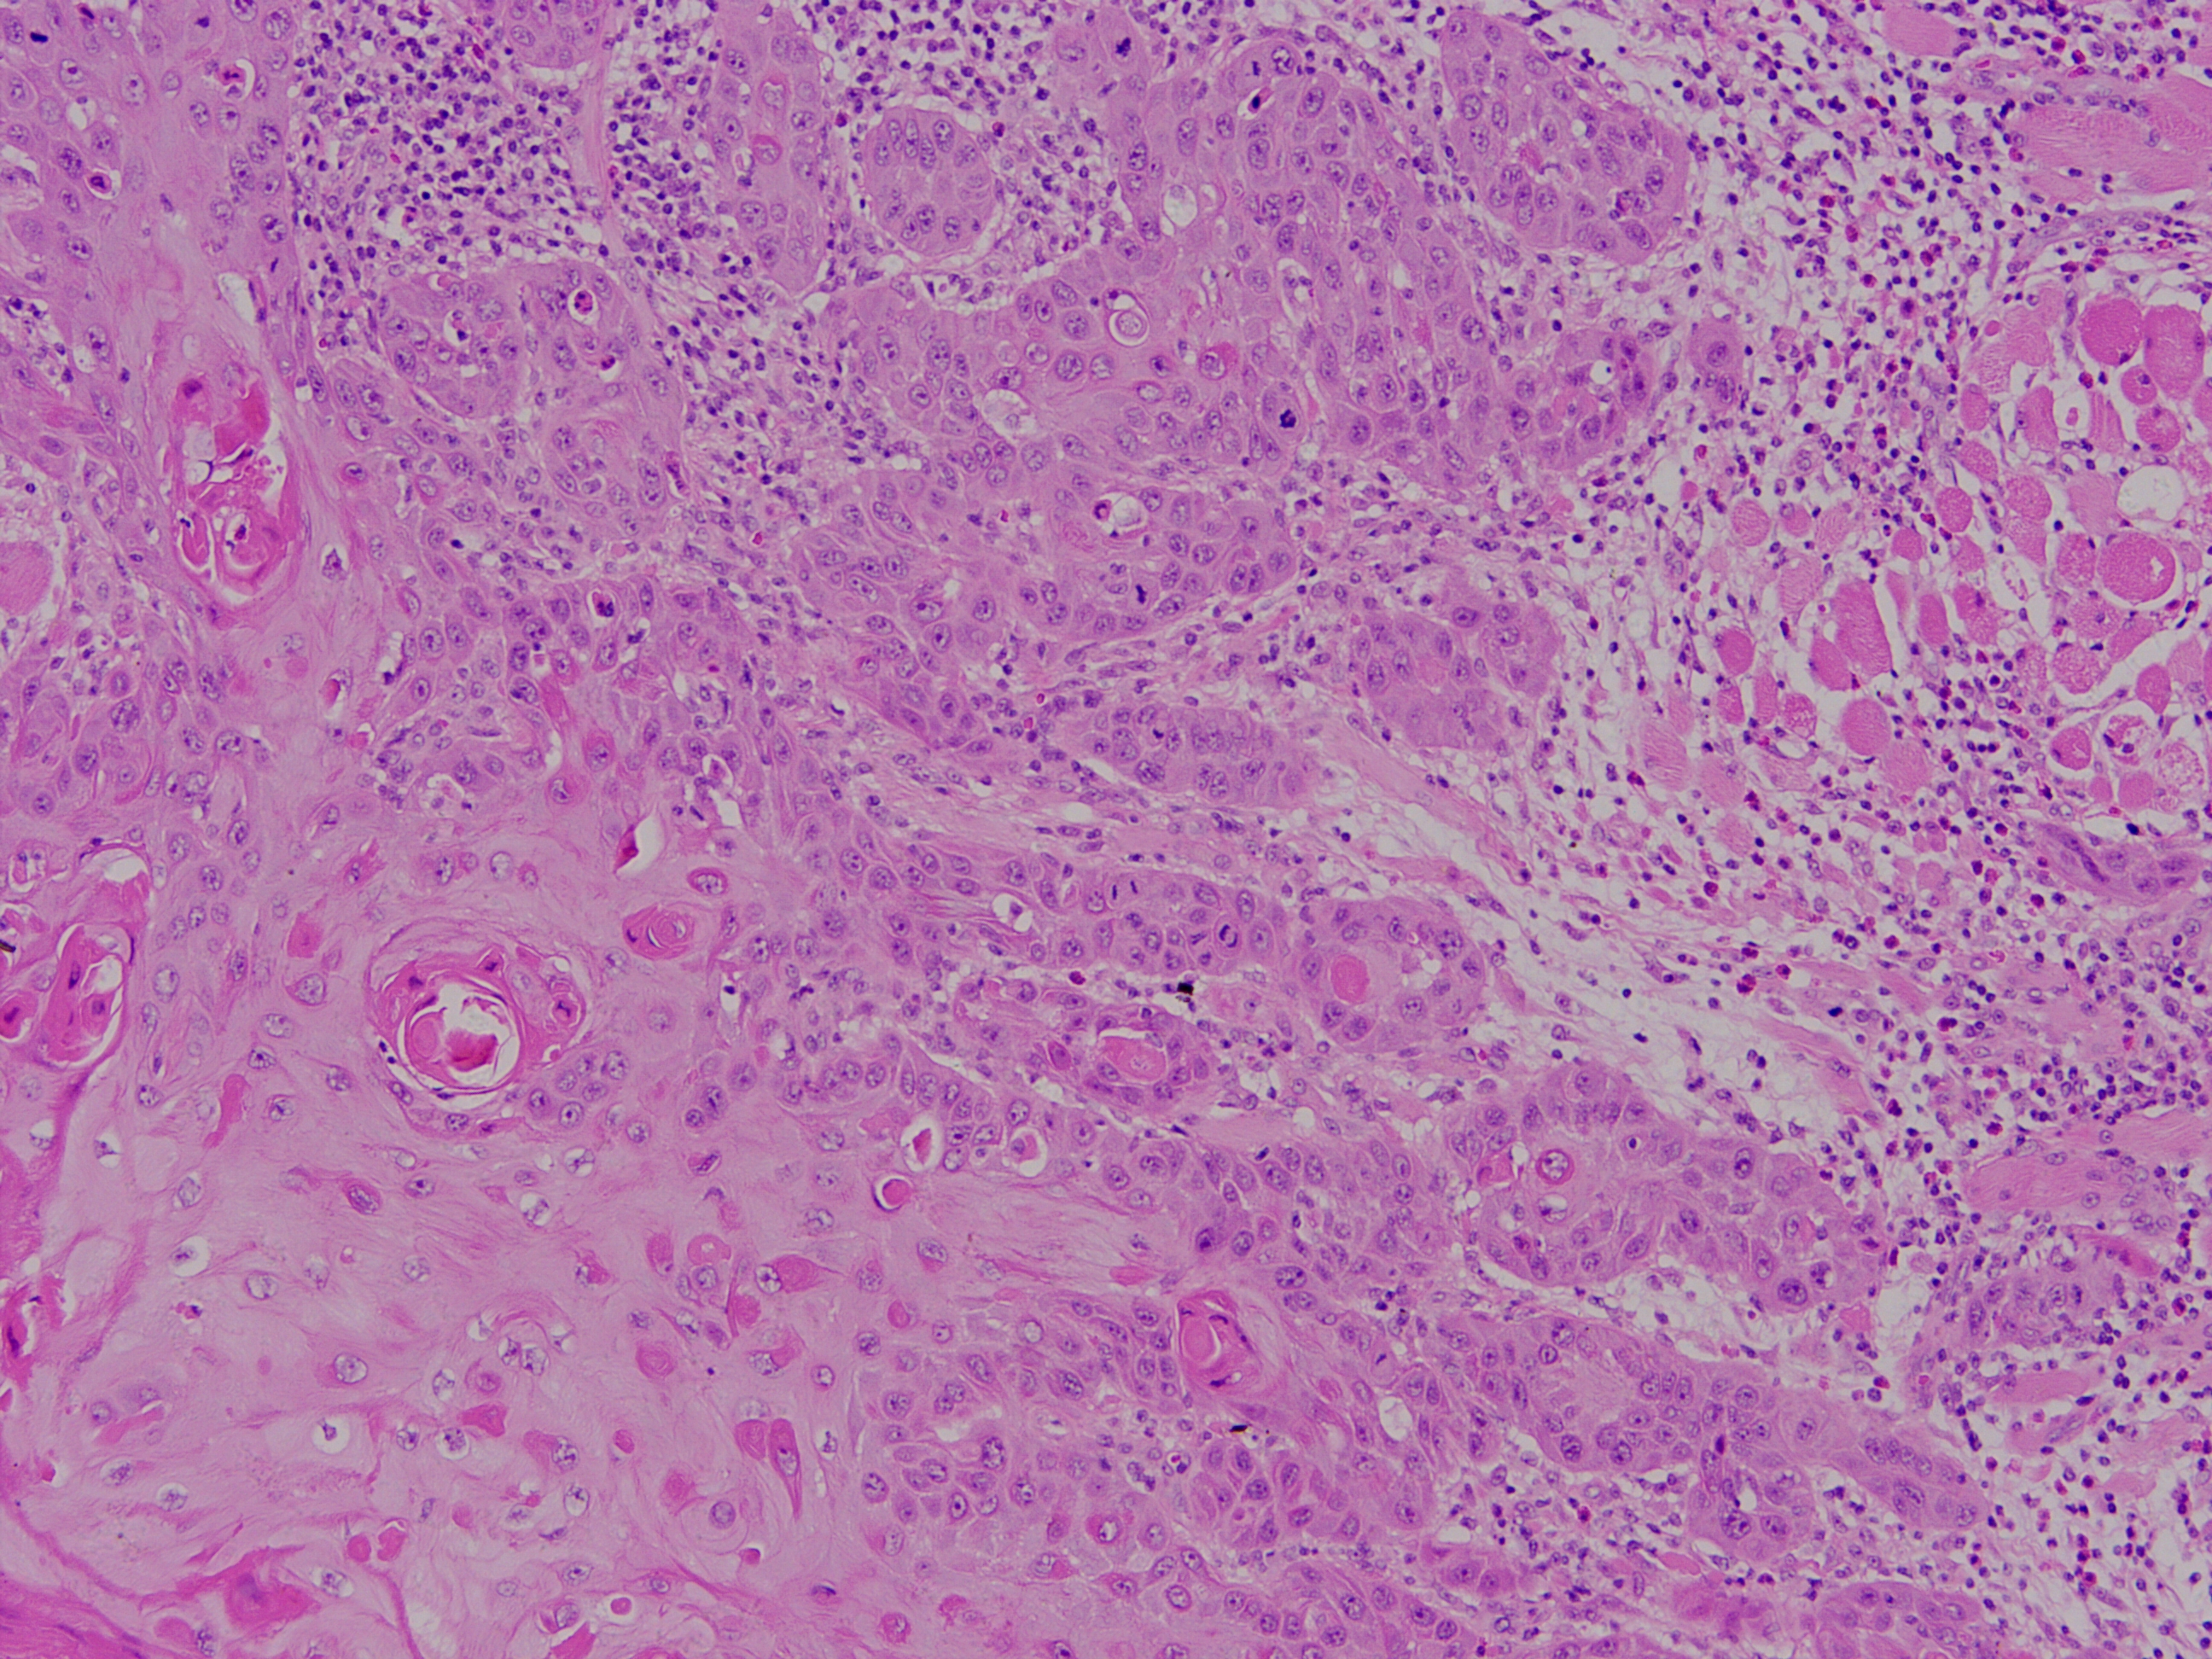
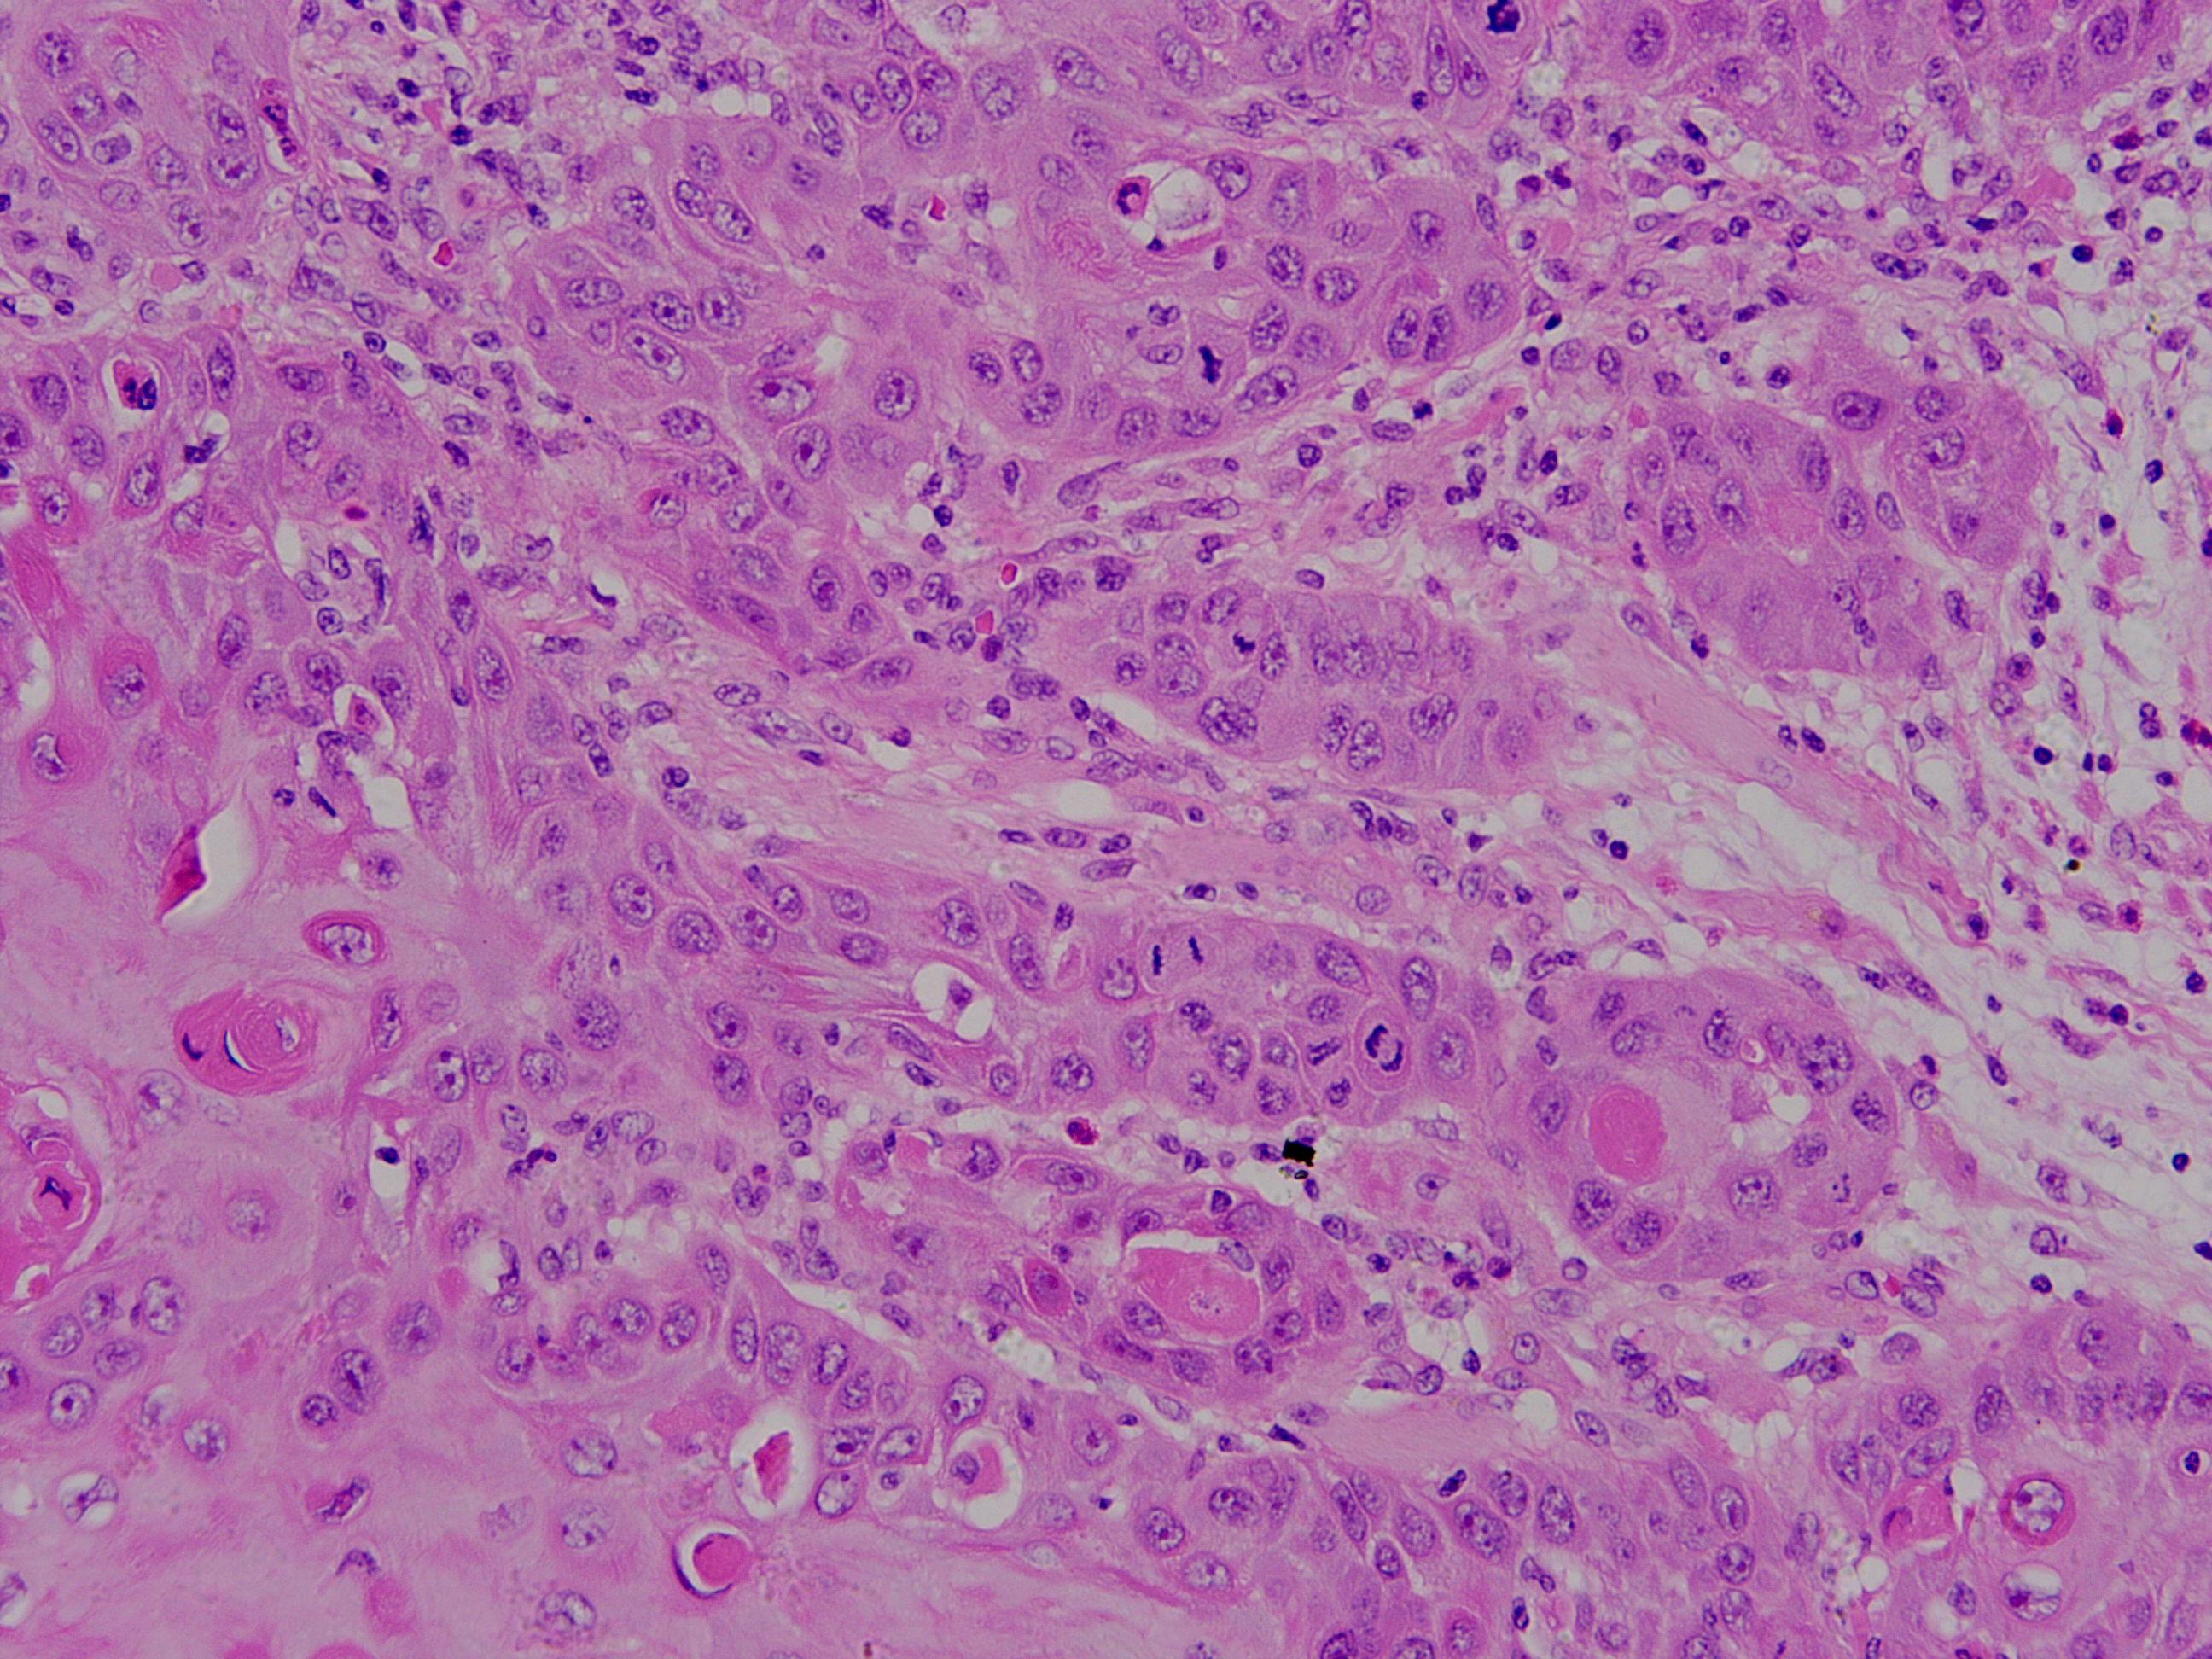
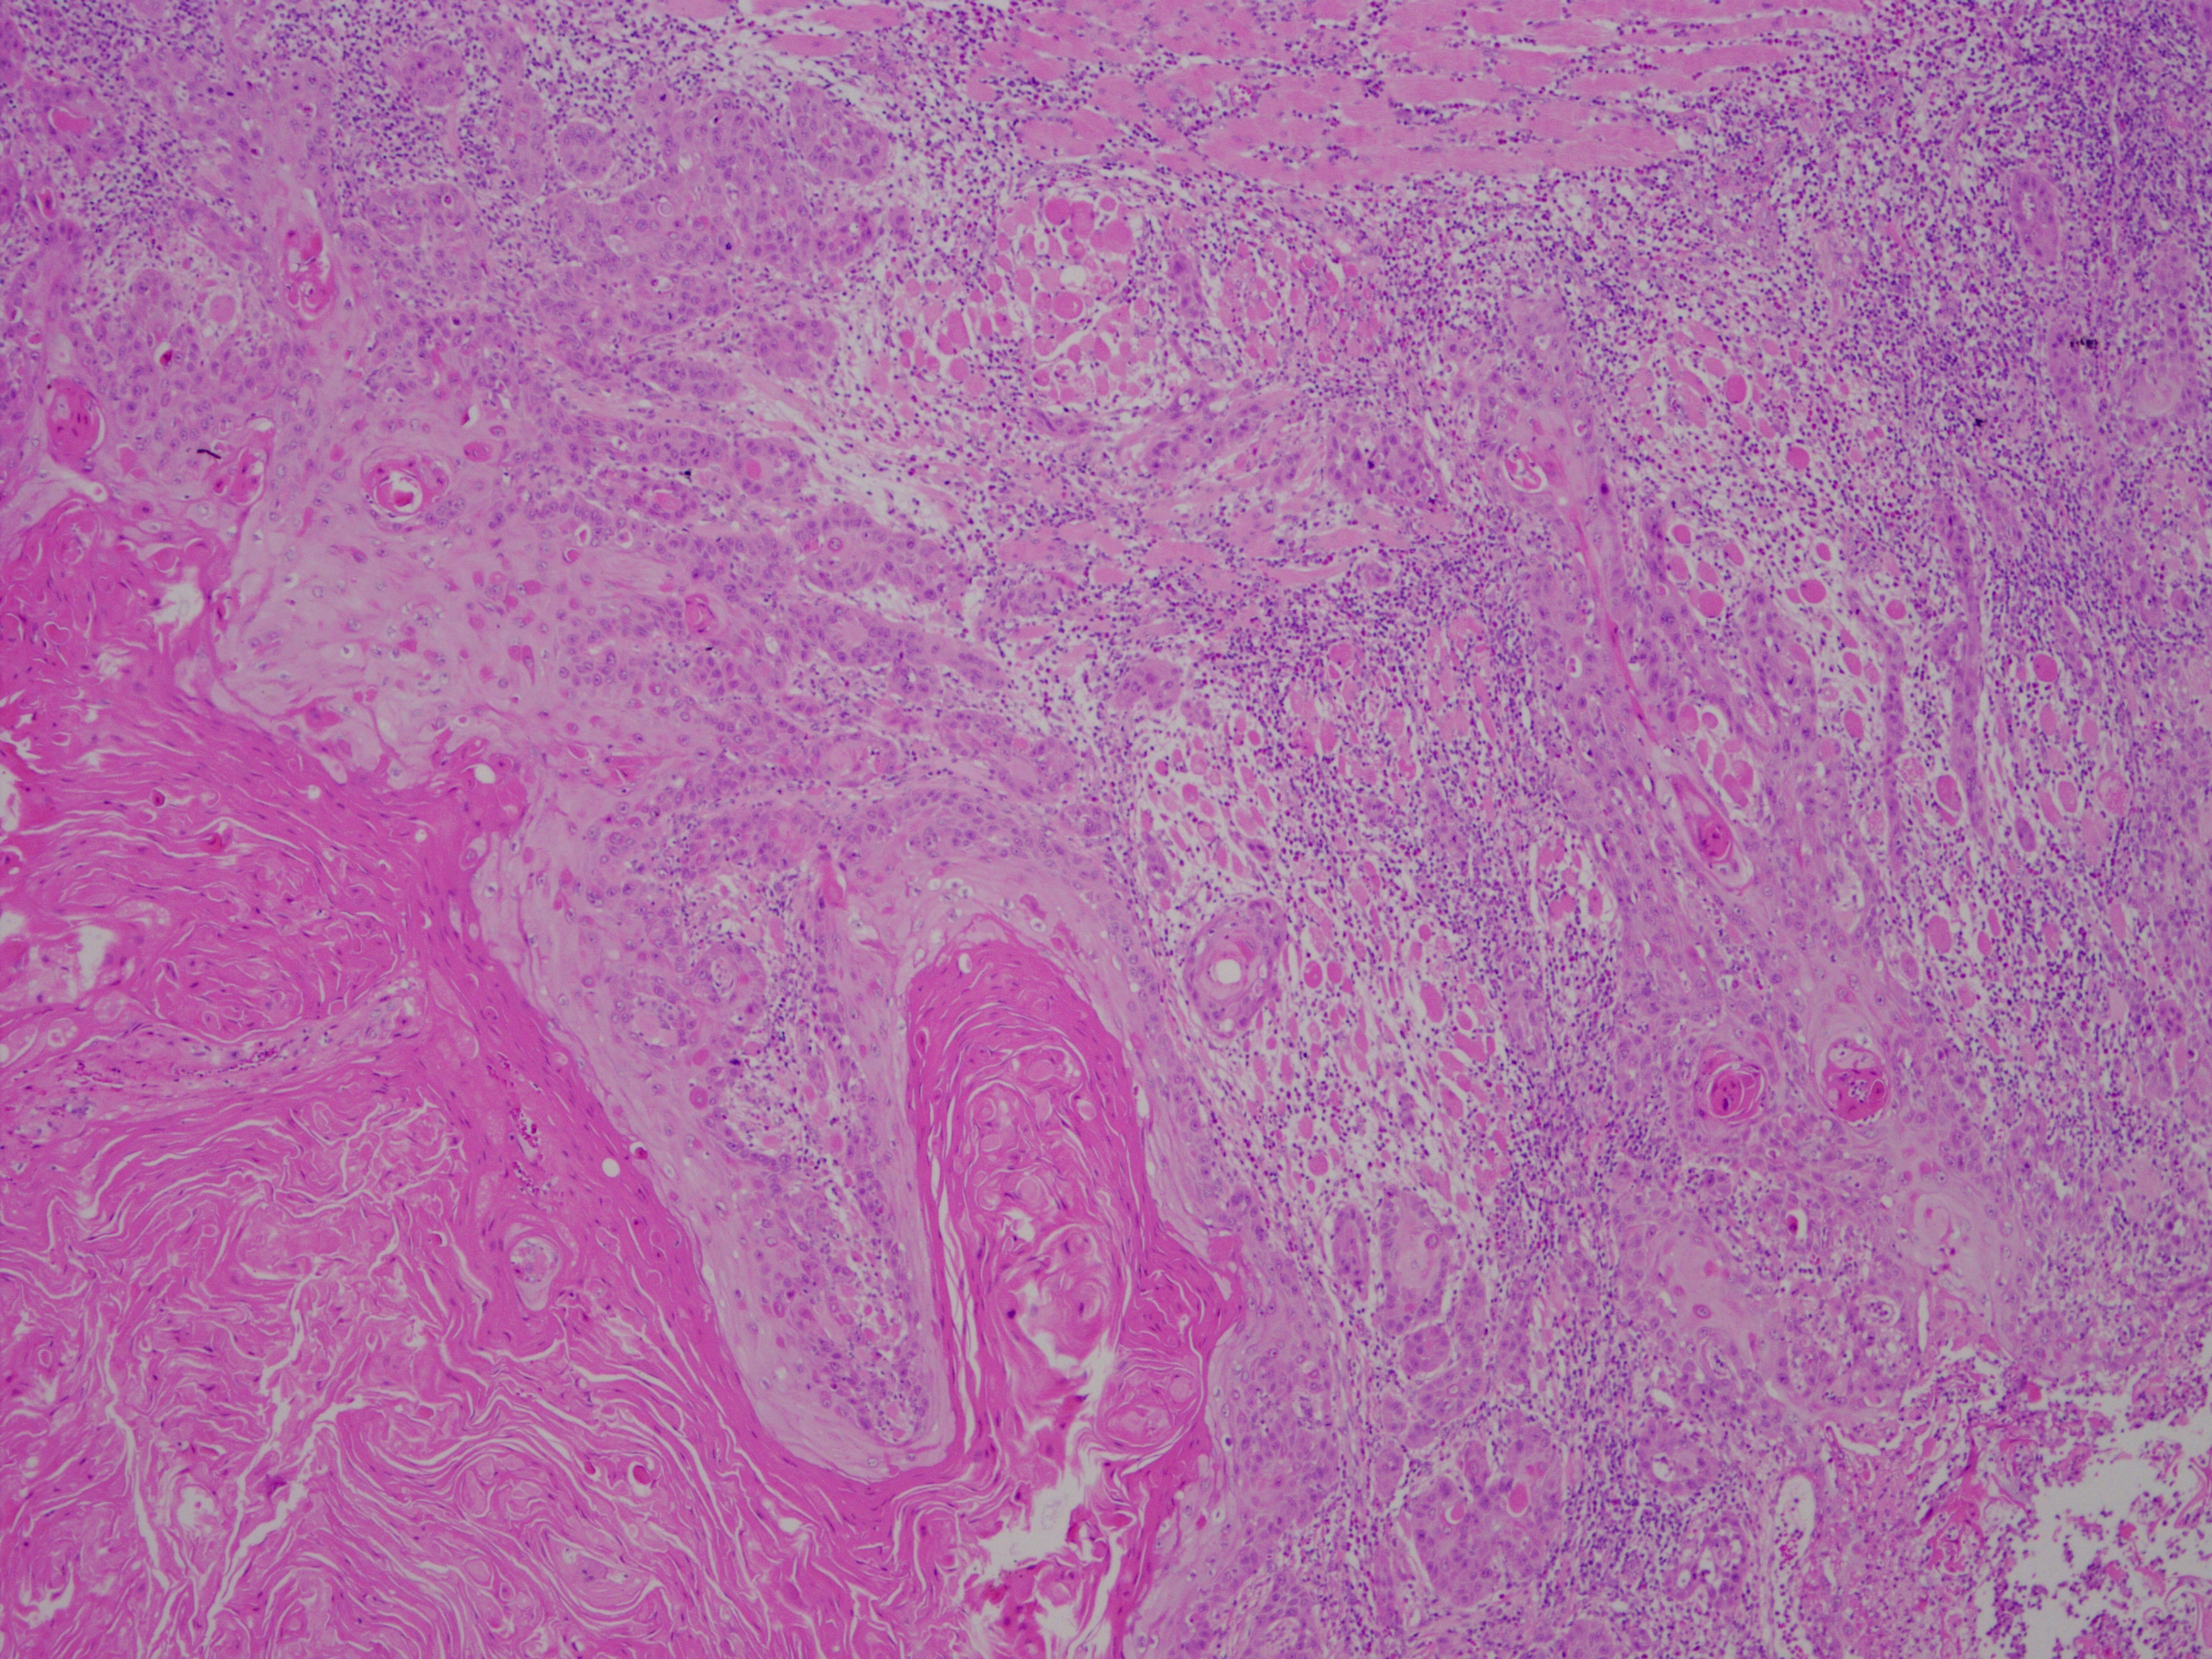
Hematoxylin and eosin section from the tongue, with the center of the lesion photographed through the microscope with objectives of 10×, 20× and 4×, in that order.
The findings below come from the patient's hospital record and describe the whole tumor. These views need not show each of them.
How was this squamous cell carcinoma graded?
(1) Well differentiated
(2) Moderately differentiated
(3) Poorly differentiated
Well differentiated (option 1).
Recorded findings include perineural invasion and lymph node metastasis. No evidence of vascular invasion is recorded. The surgical margin was clear of tumor.